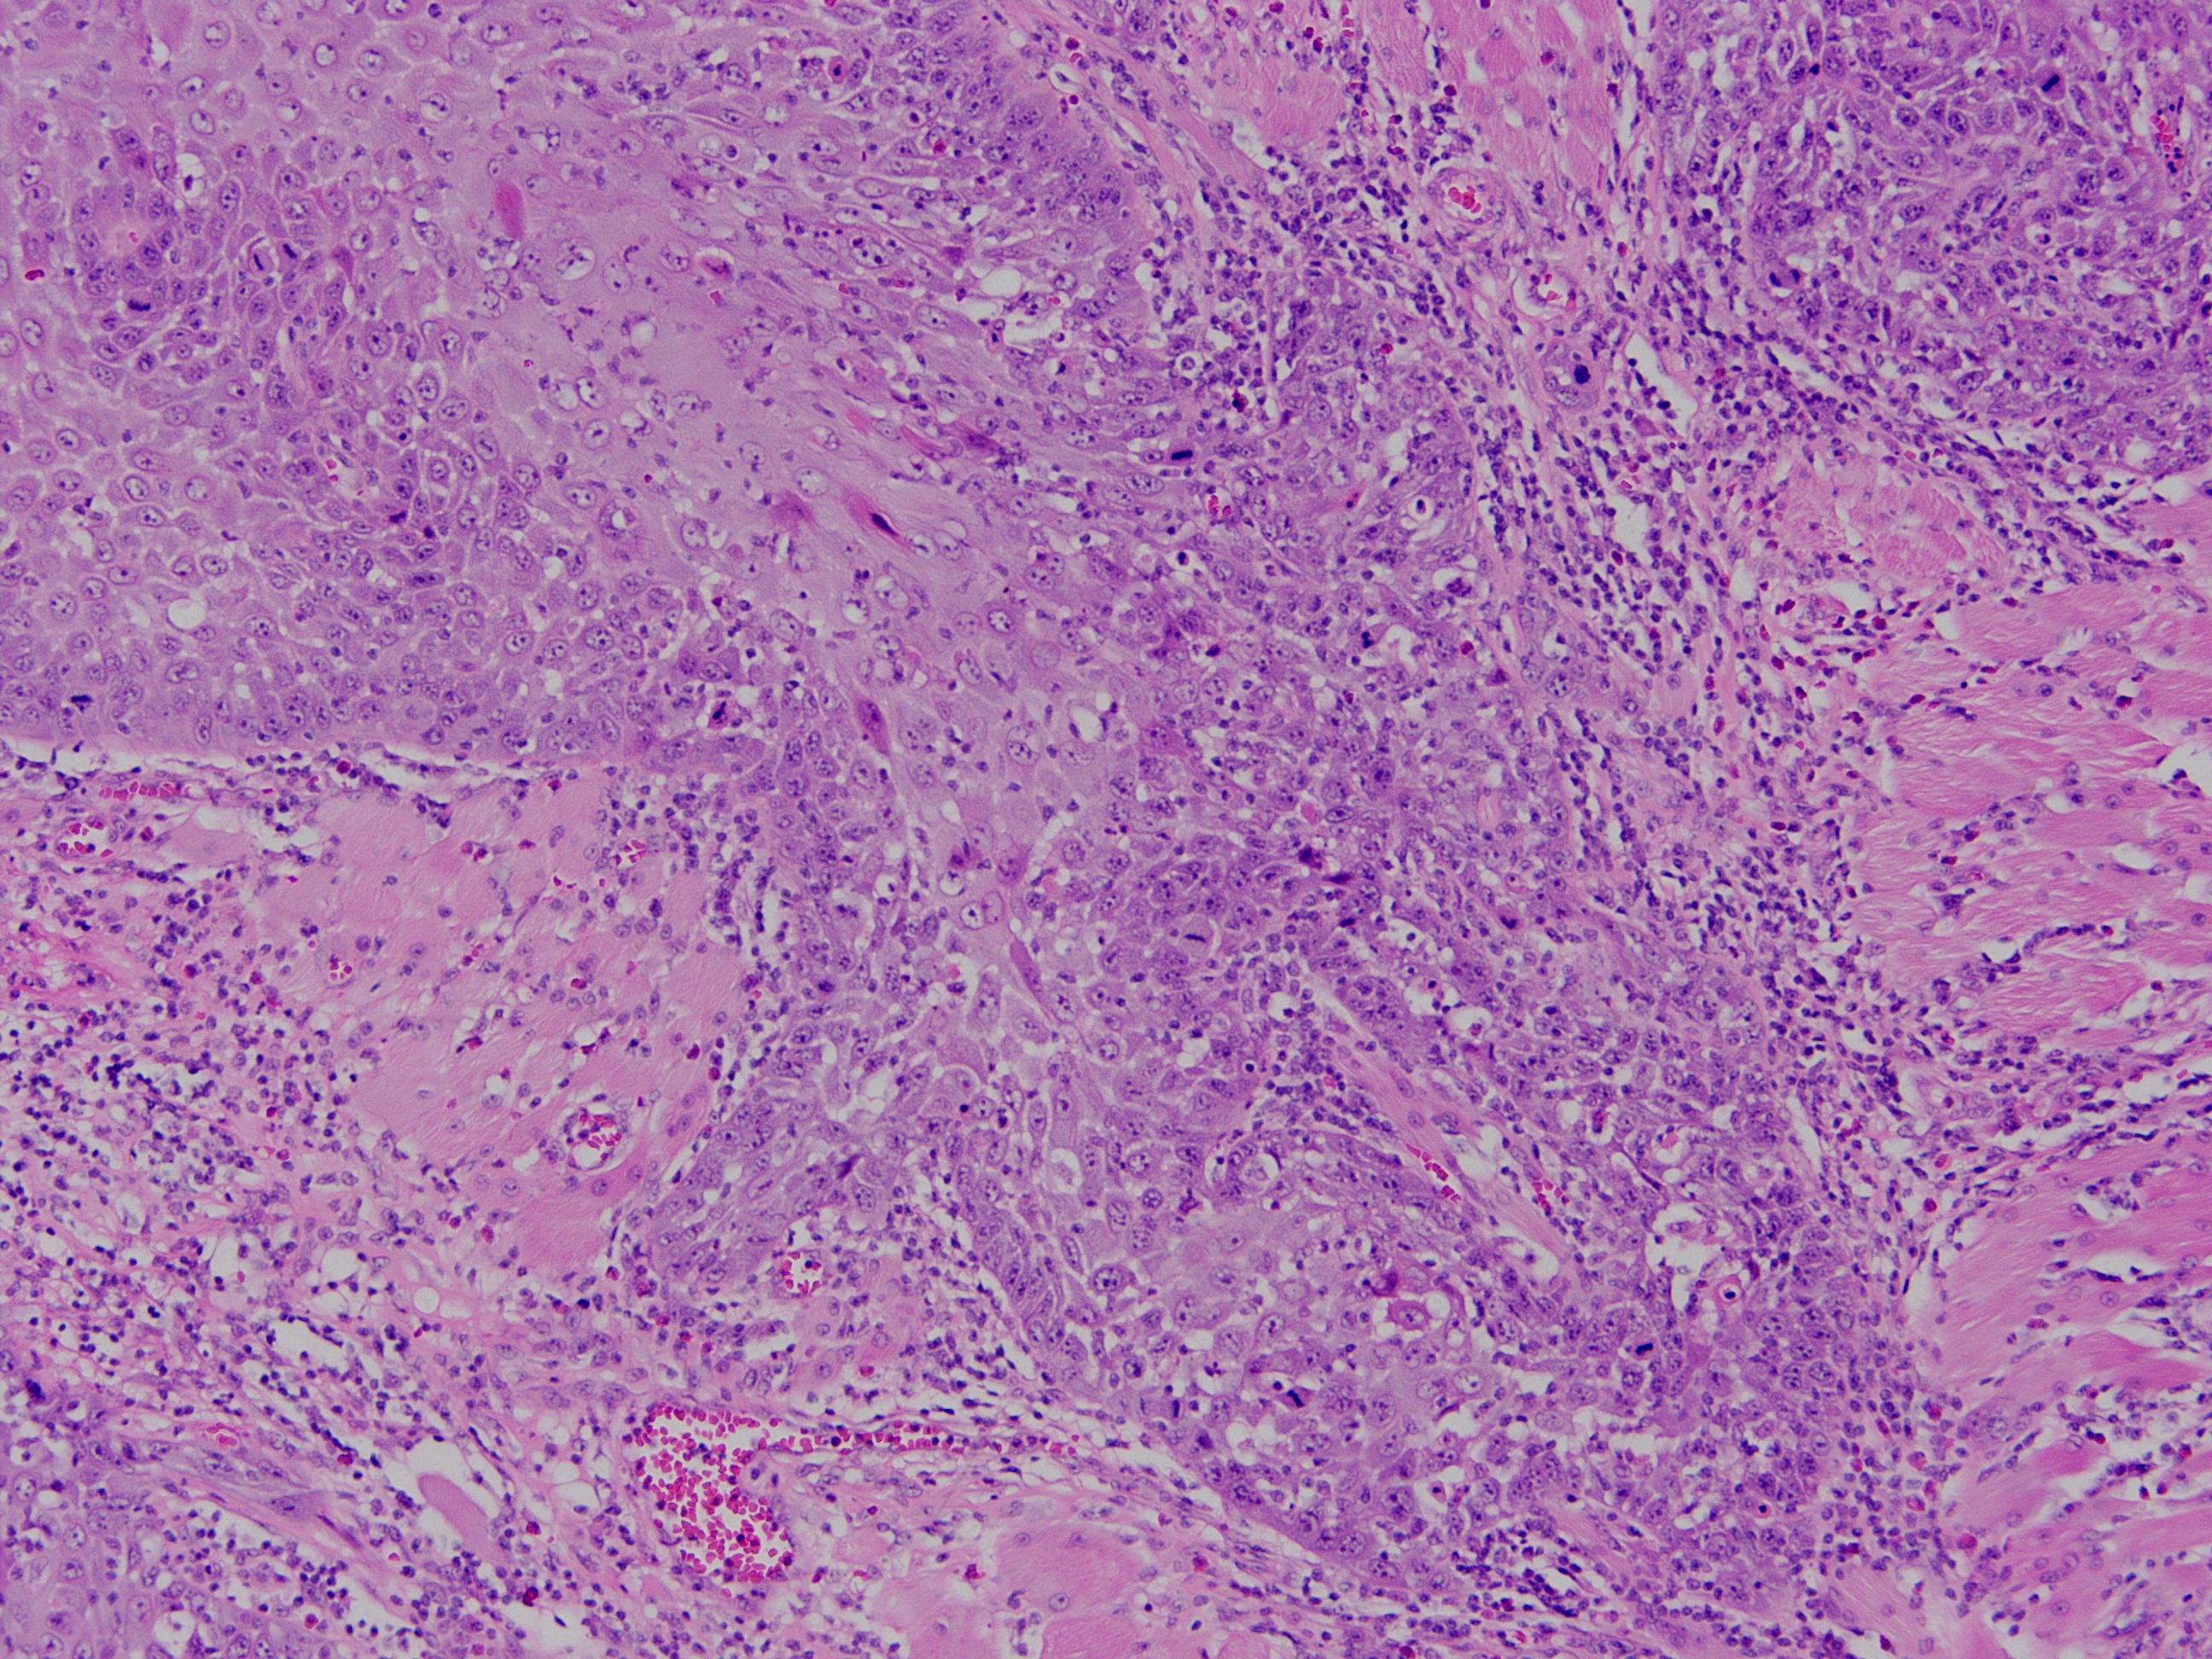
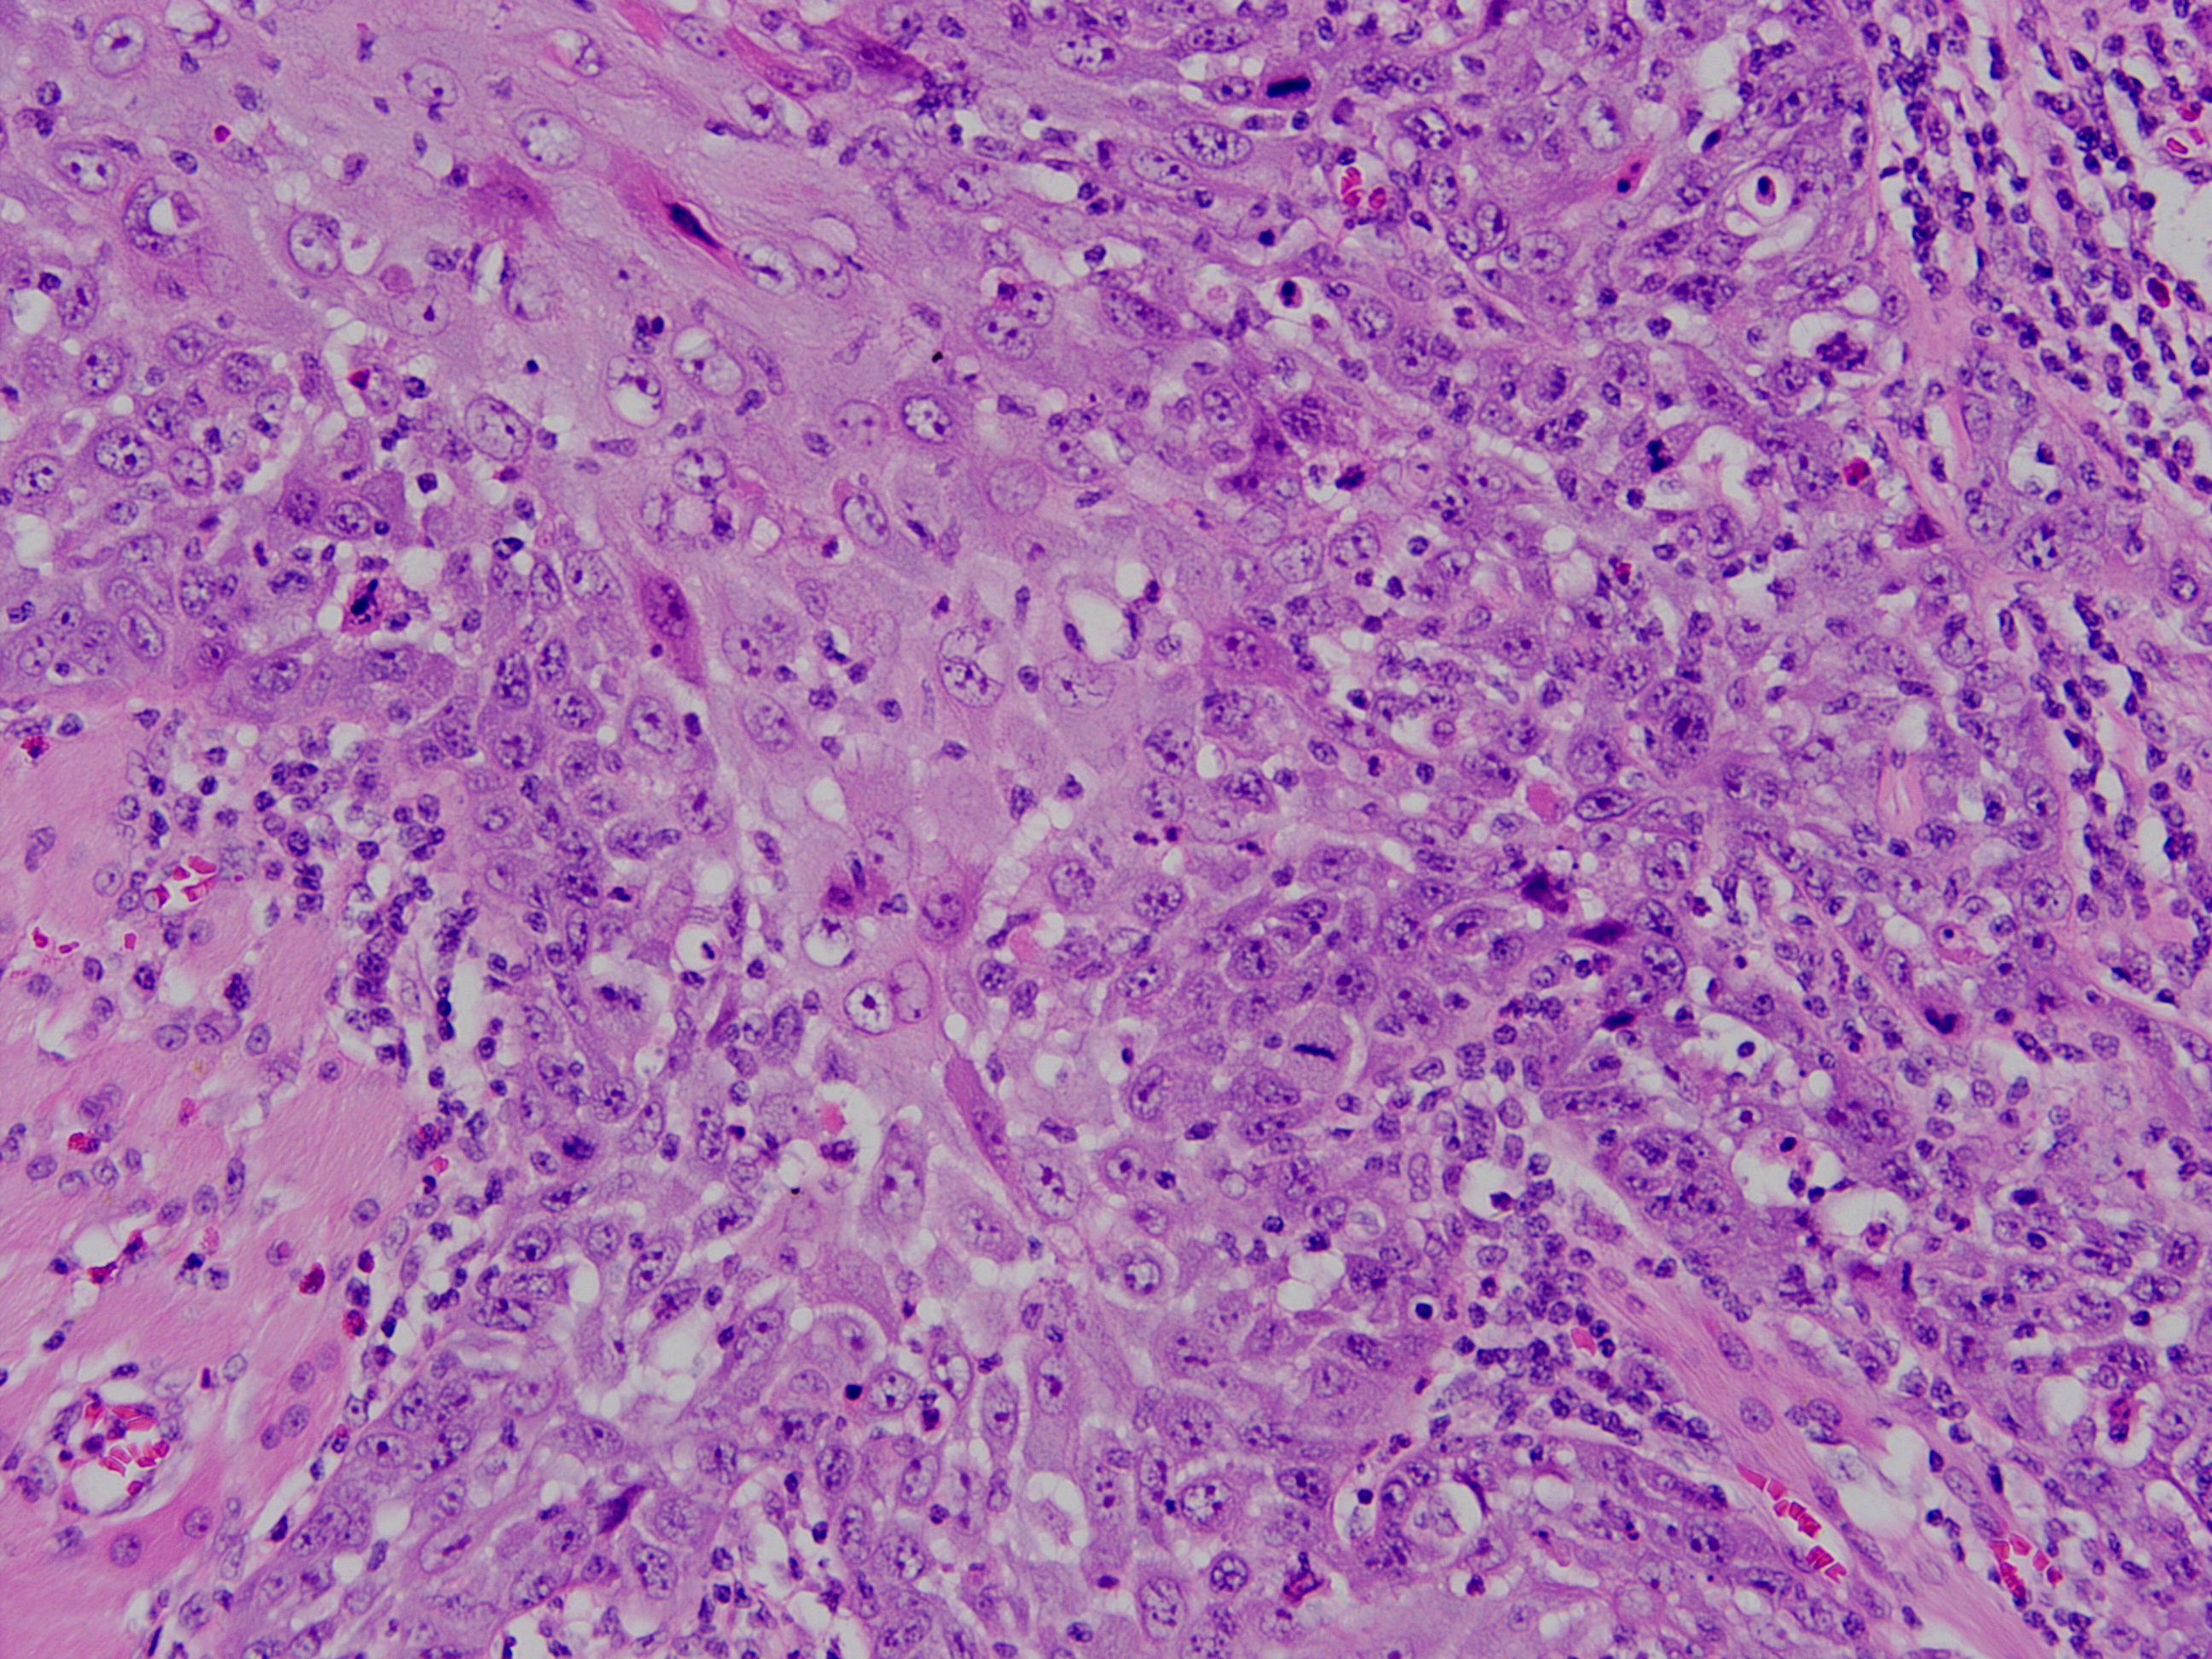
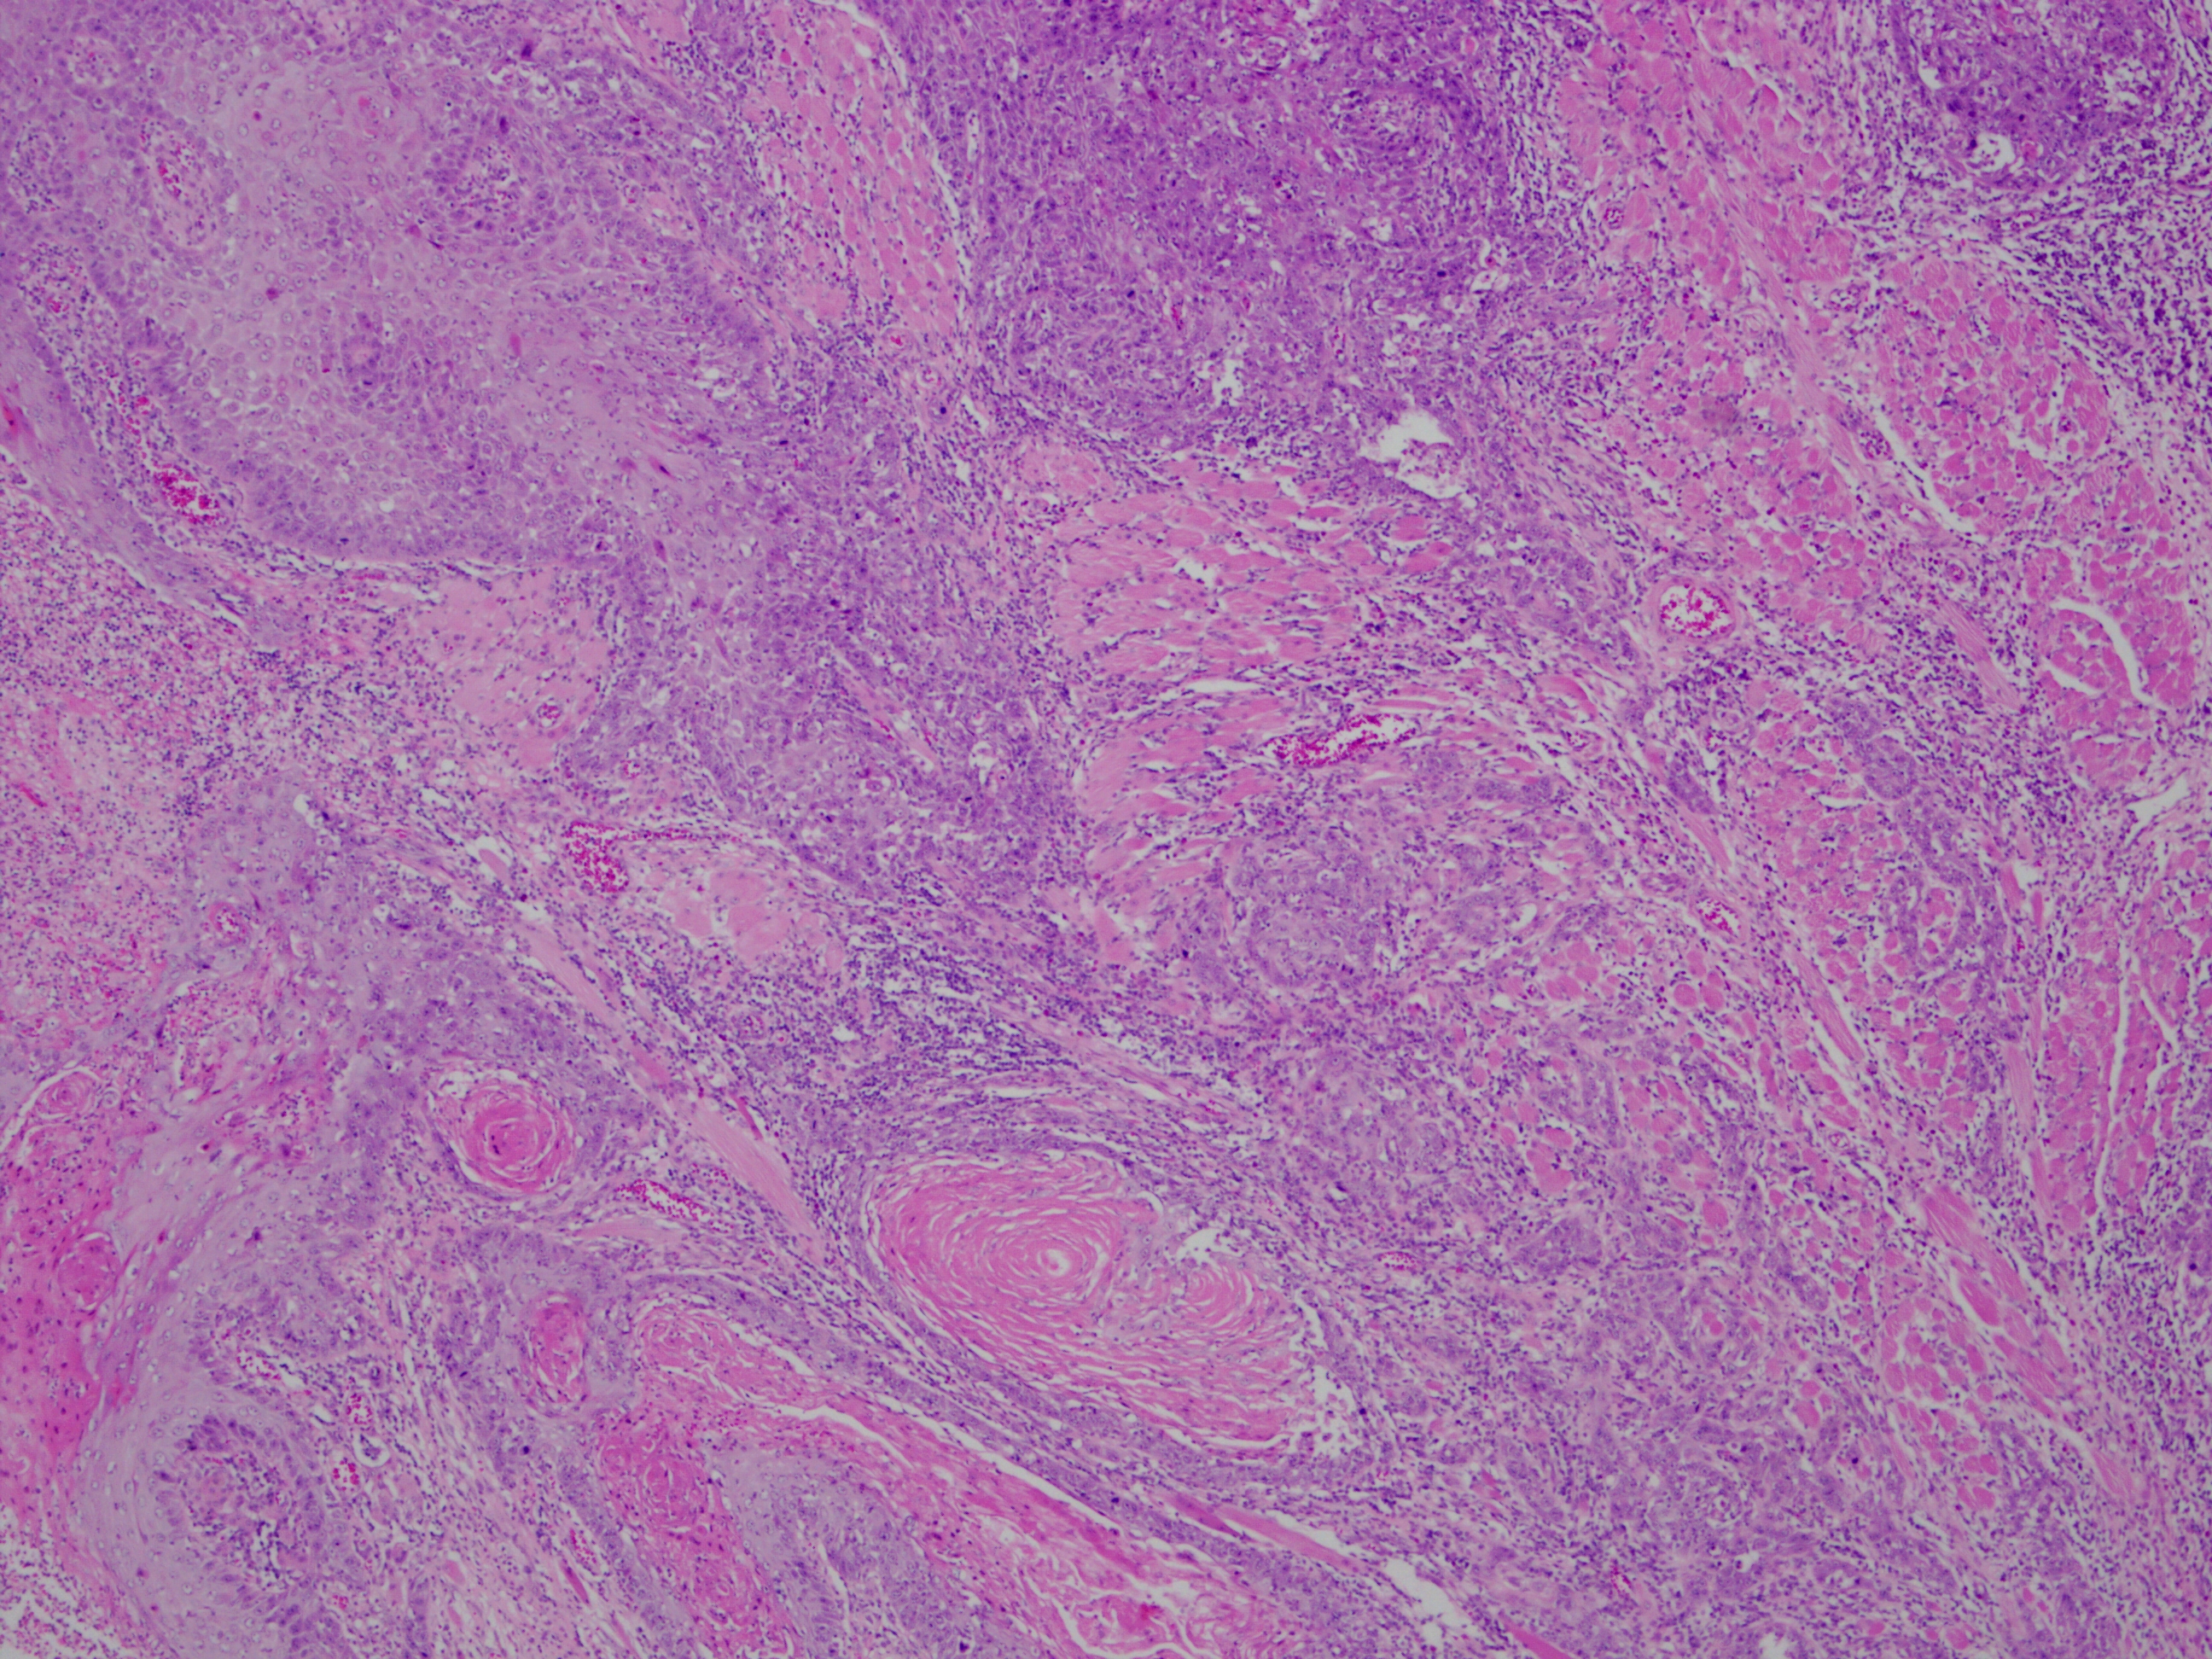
Formalin-fixed, paraffin-embedded tissue from the tongue, stained with H&E; three views of one area from the central part of the tumor at total magnifications of 100×, 200× and 40×, in that order.
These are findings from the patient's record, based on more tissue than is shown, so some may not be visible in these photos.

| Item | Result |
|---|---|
| Diagnosis | oral squamous cell carcinoma |
| Differentiation | moderately differentiated |
| Intravascular tumor emboli | not noted |
| Perineural invasion | not noted |
| Regional lymph node metastasis | not noted |
| Surgical margin | negative |